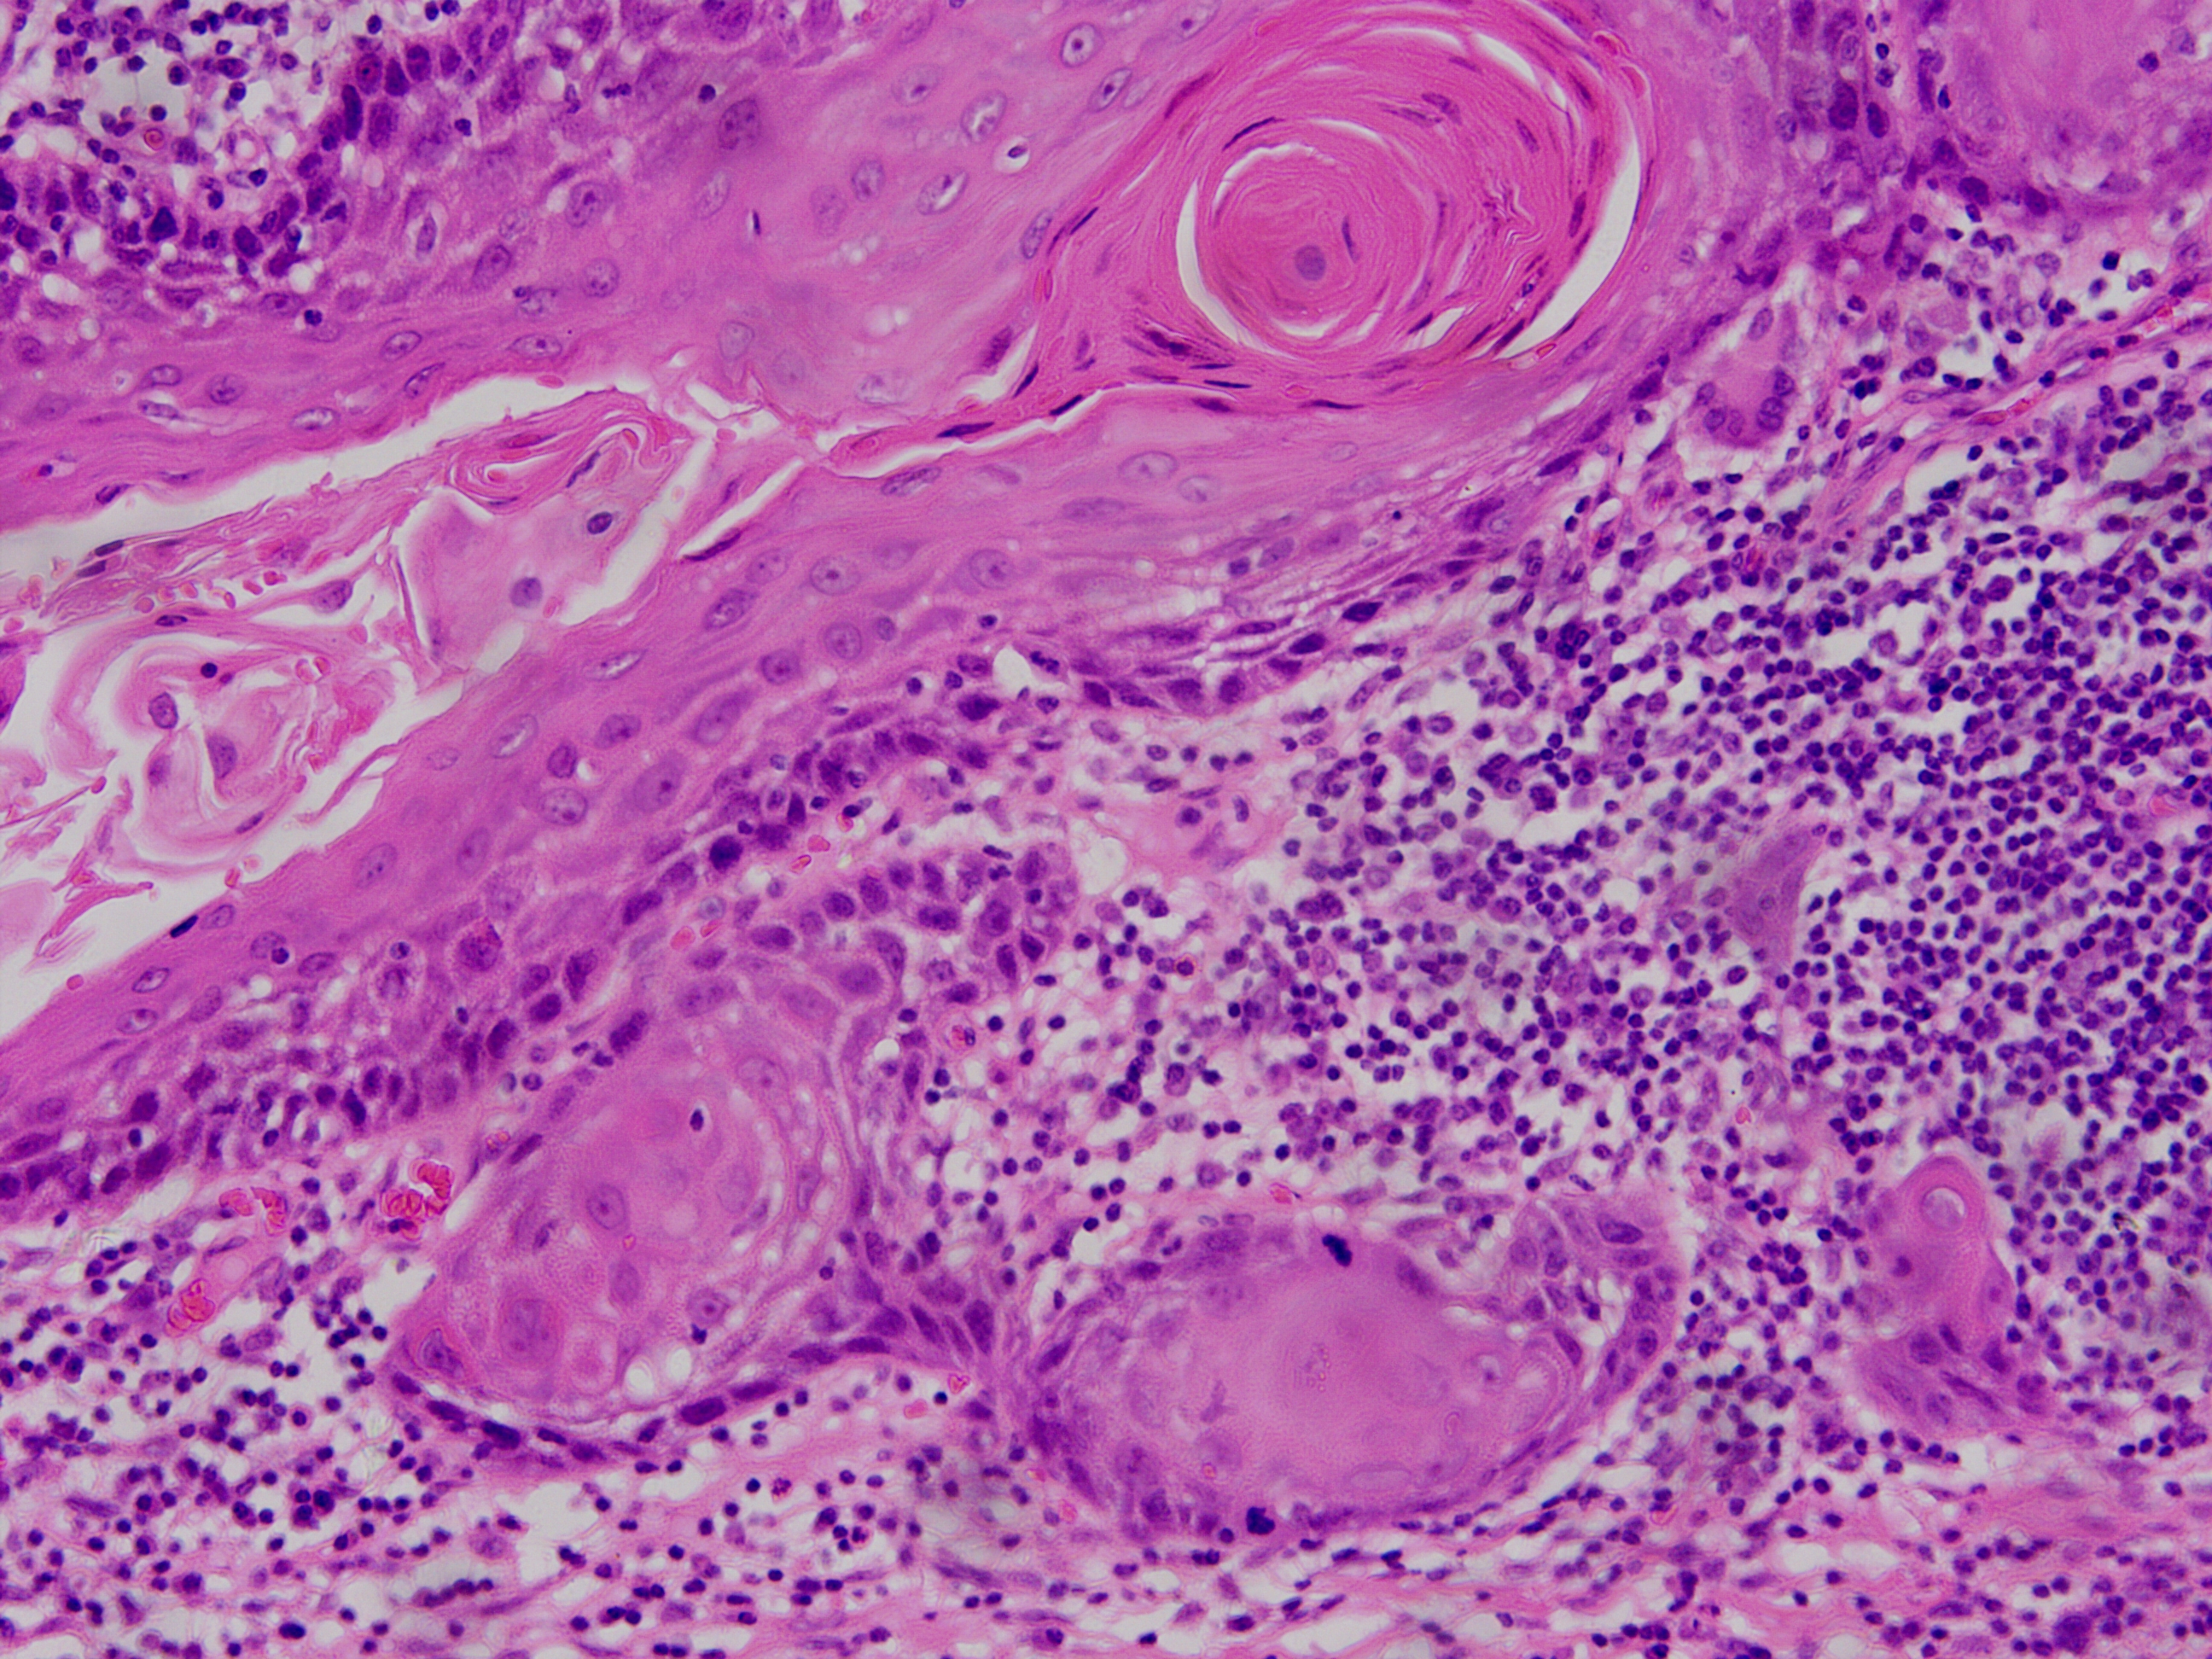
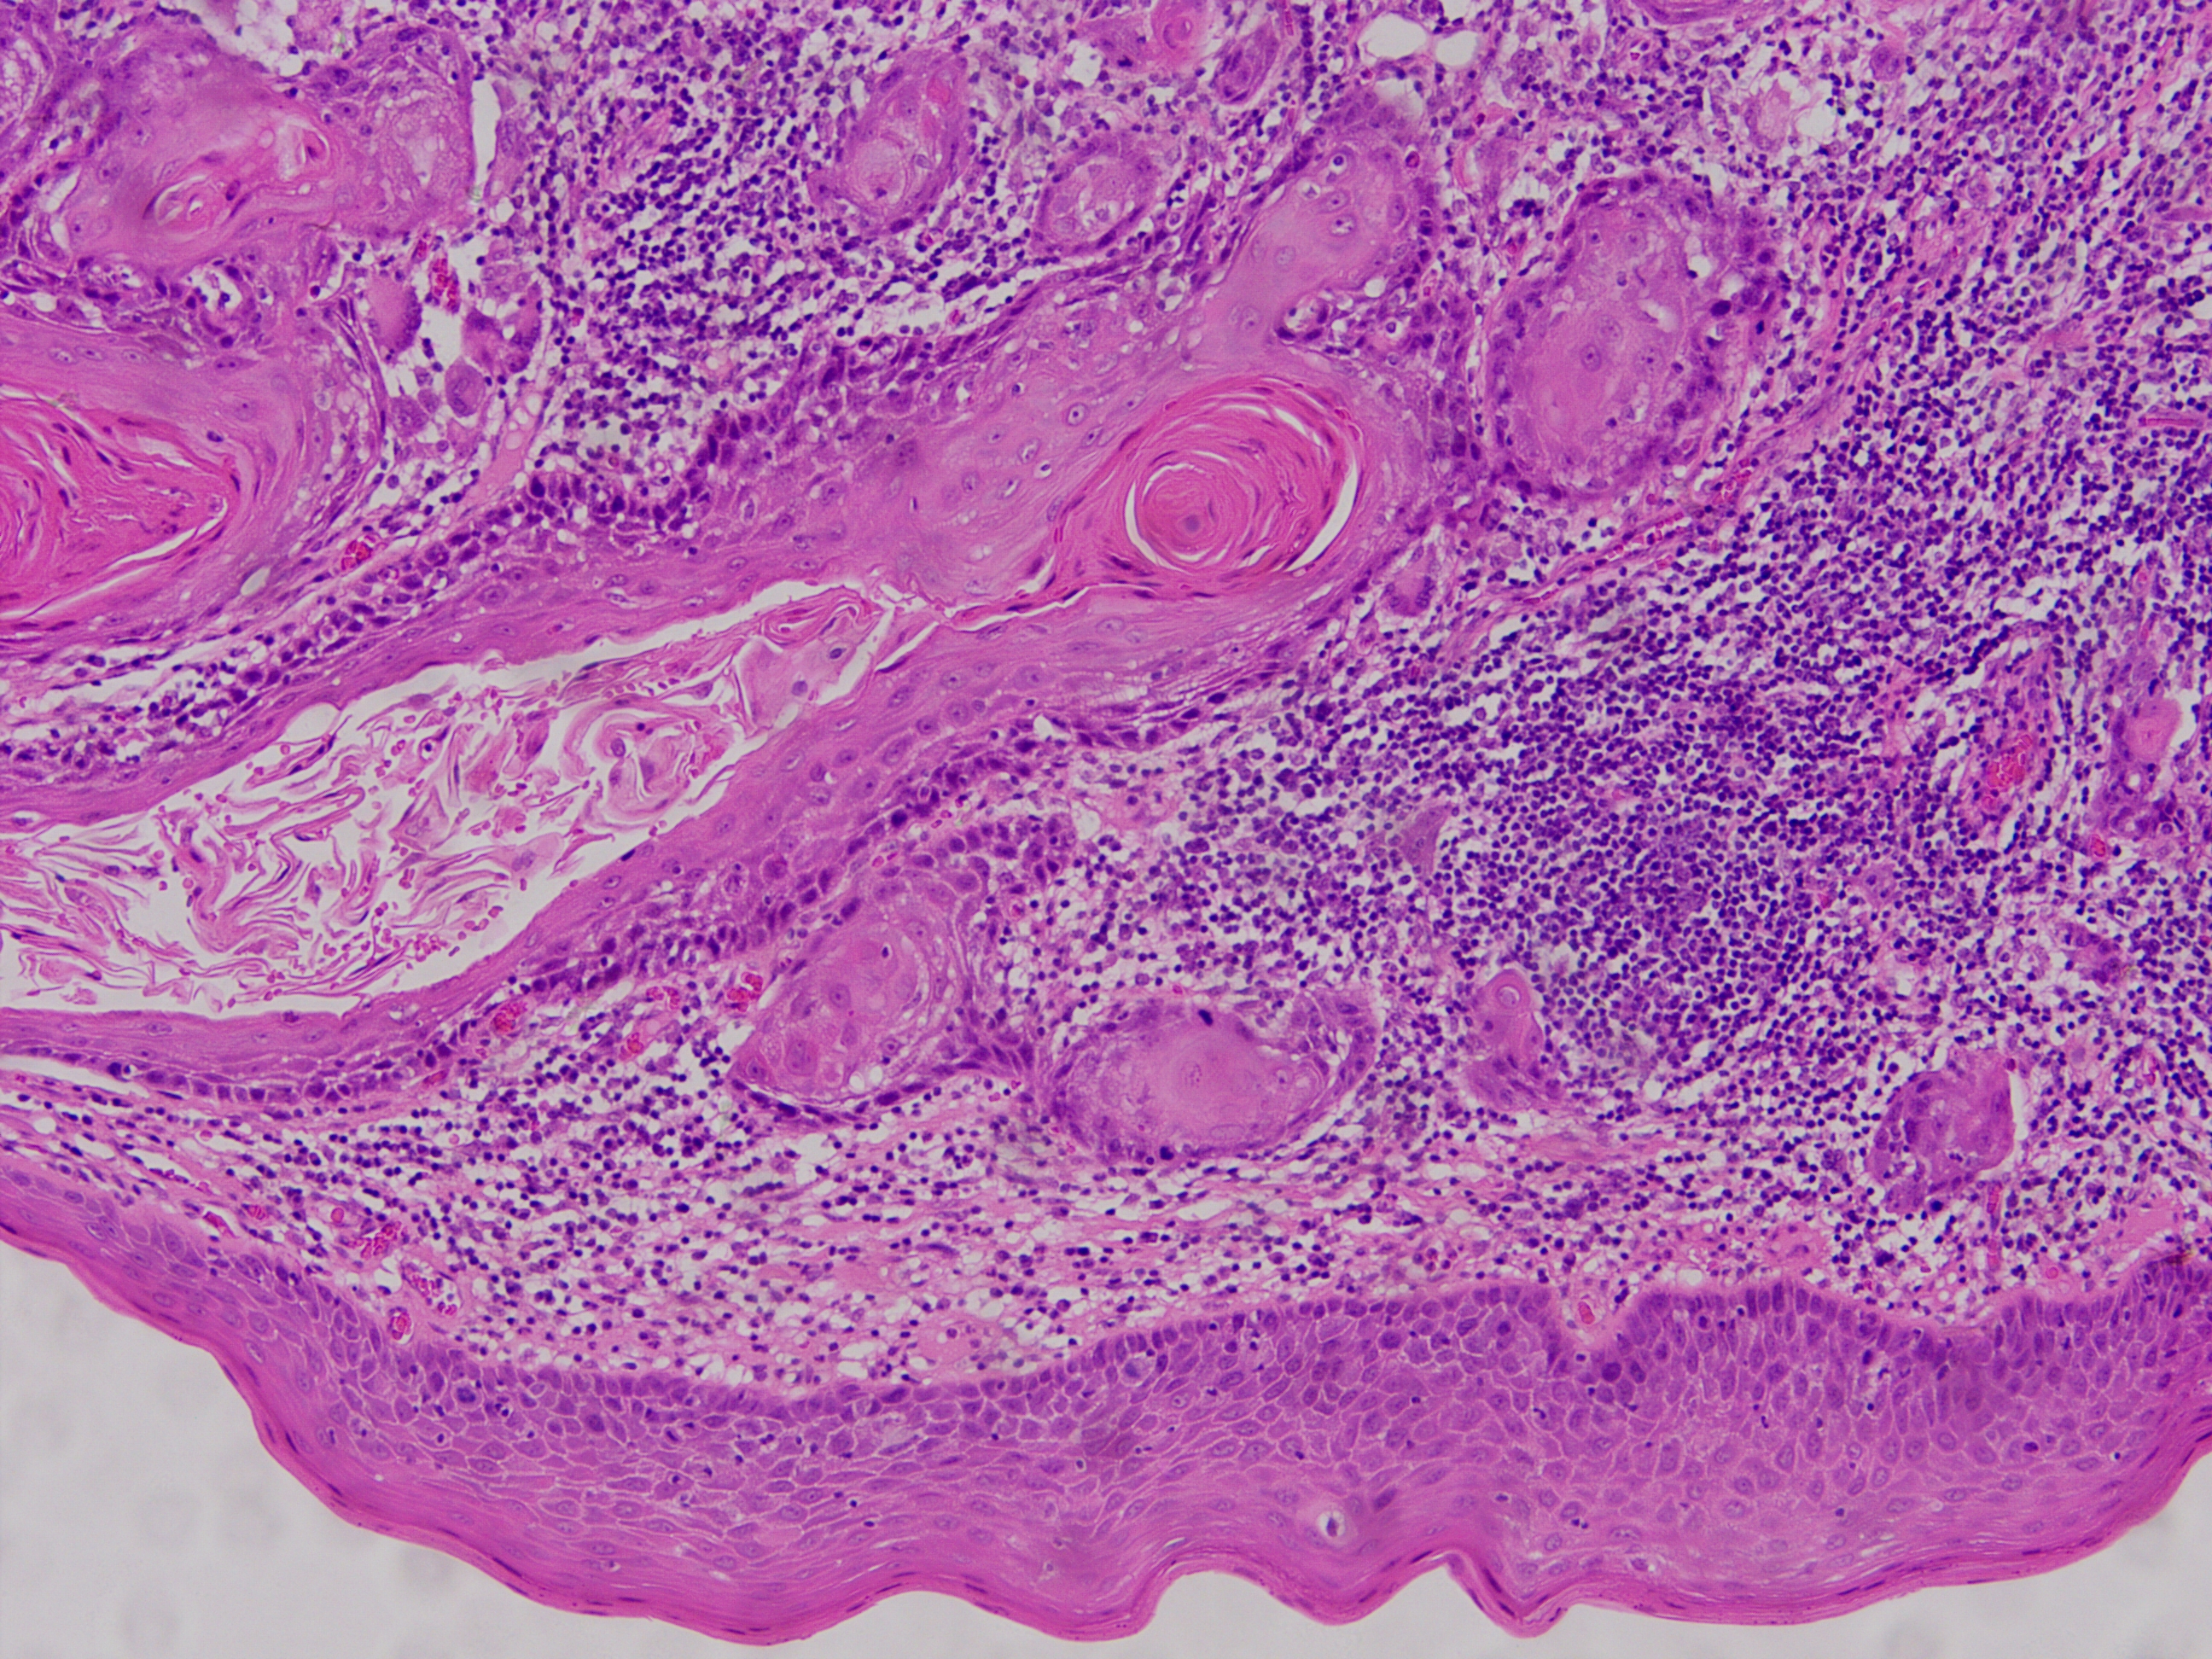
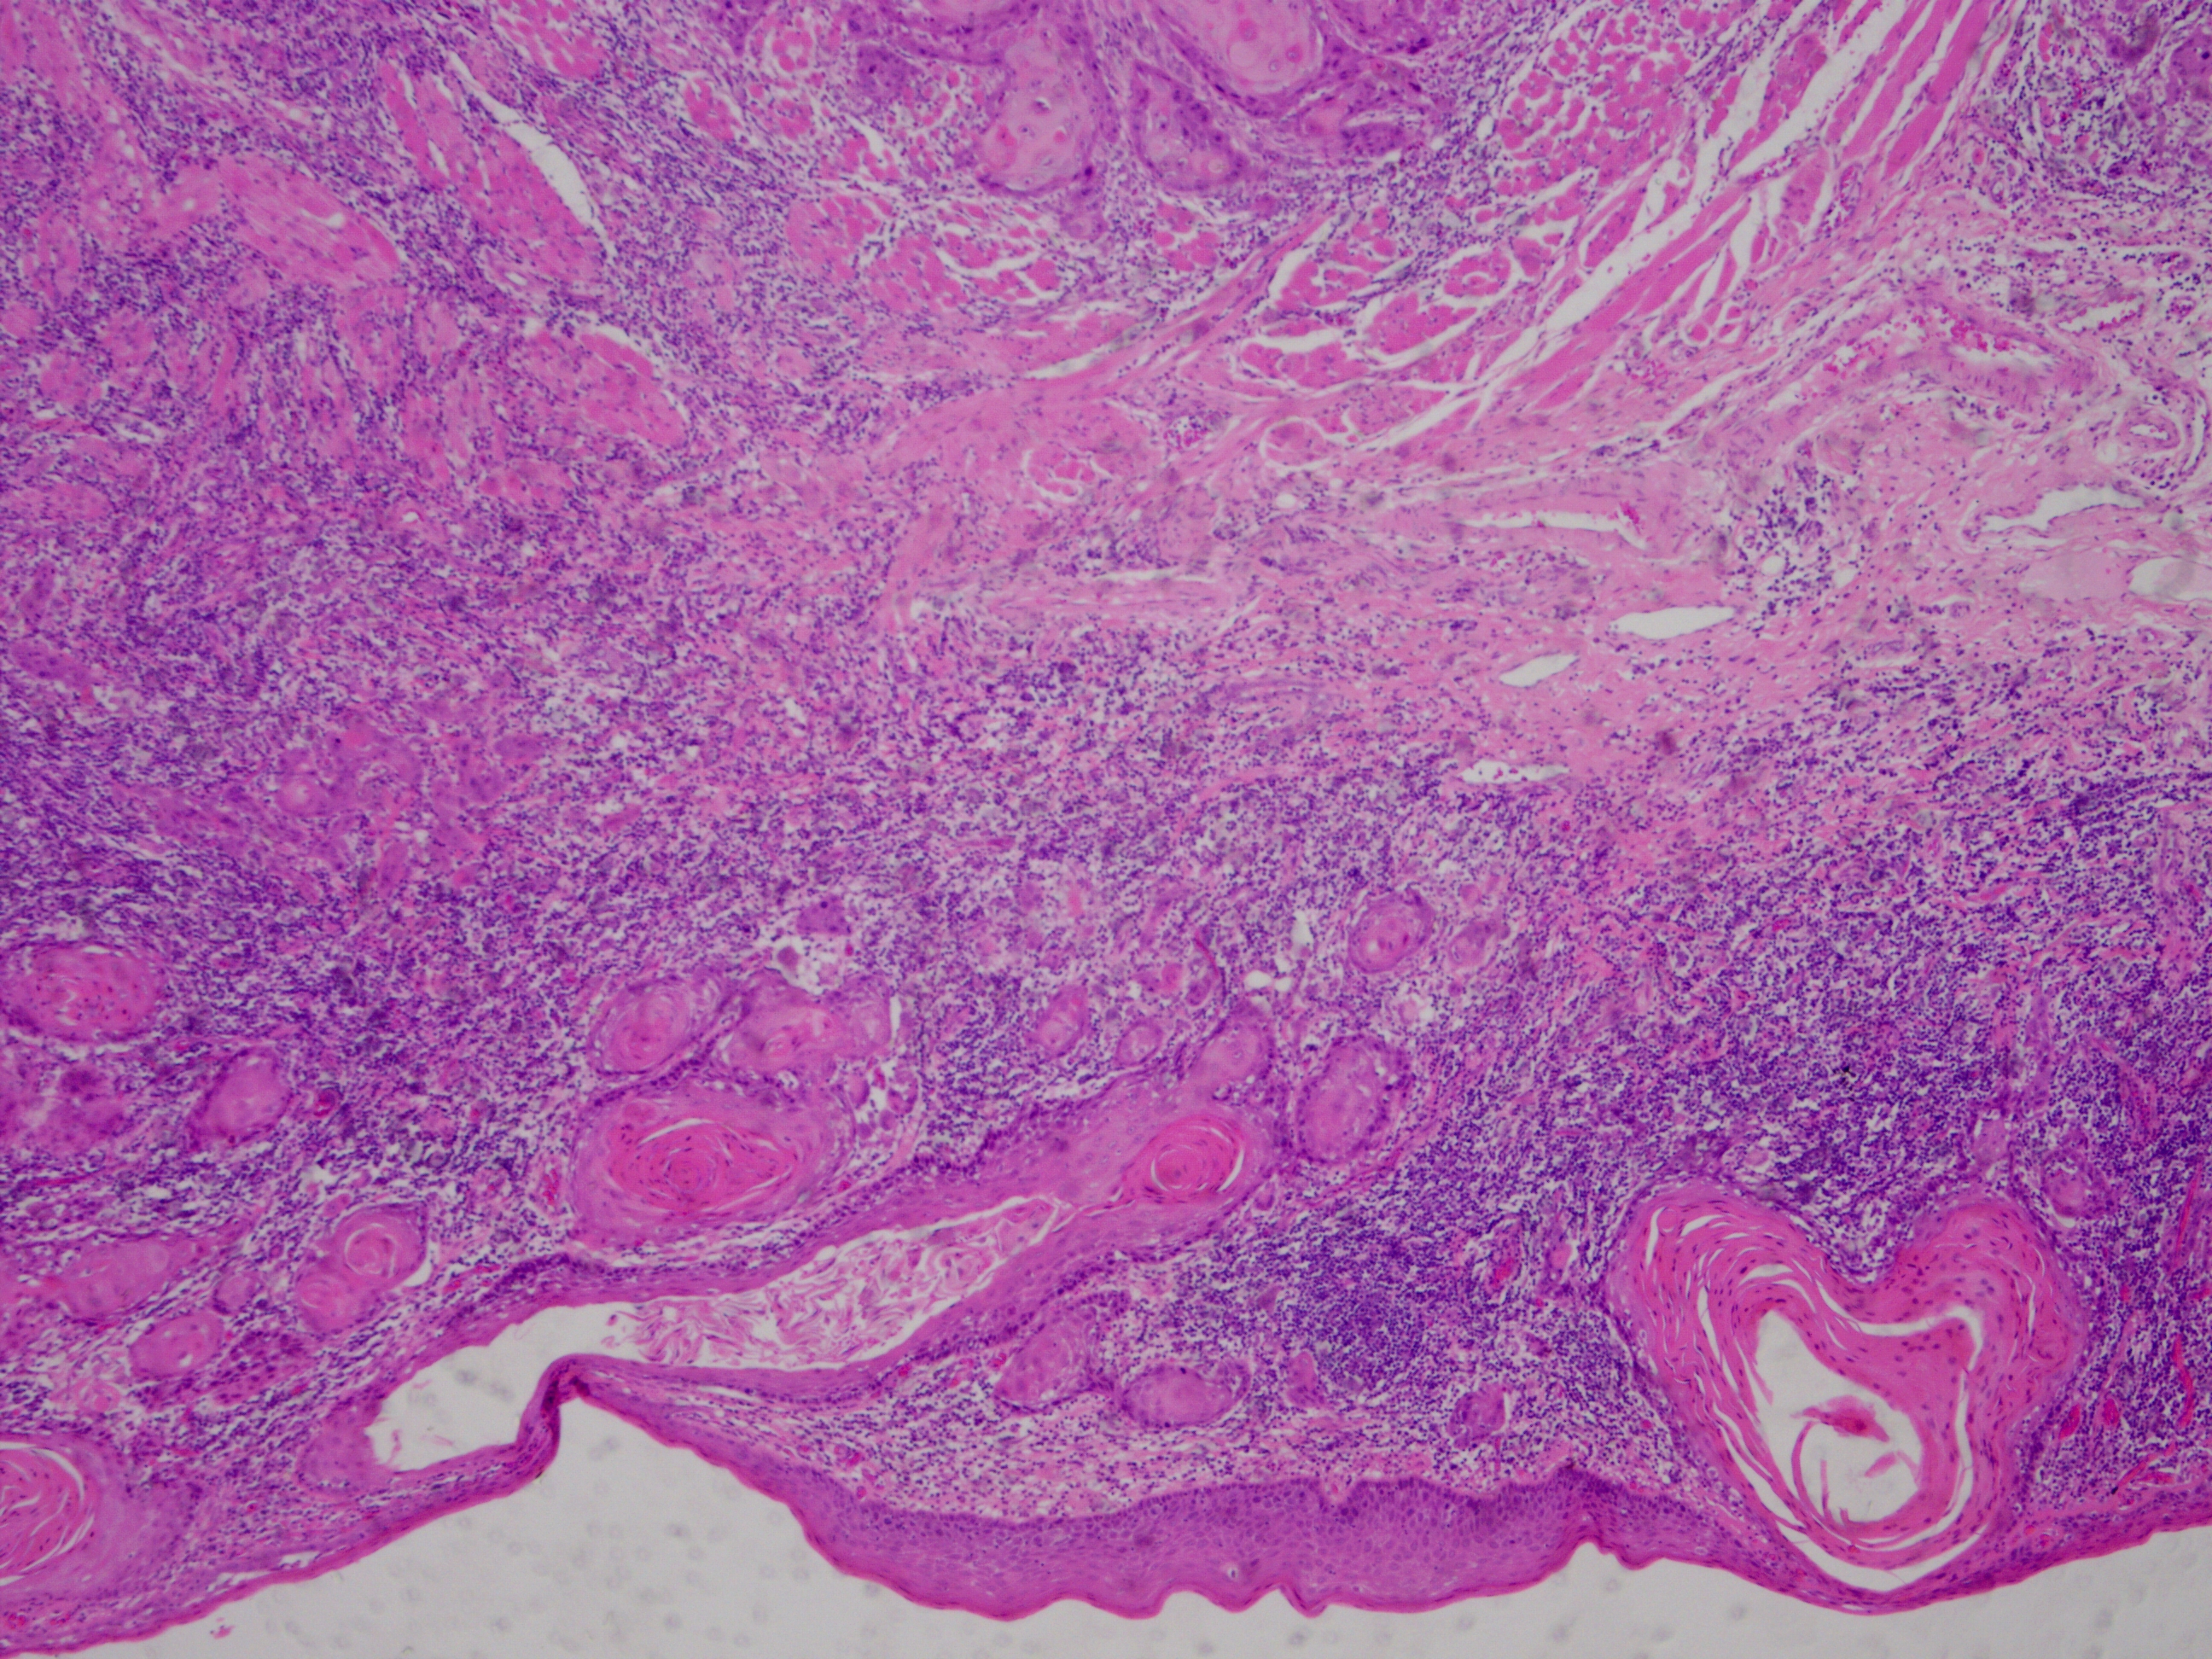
Light microscopy, hematoxylin and eosin stain, tissue from the tongue. In view is the lesion at ×200, ×100 and ×40, in that order.
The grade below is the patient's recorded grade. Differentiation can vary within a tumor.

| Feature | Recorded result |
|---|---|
| Diagnosis | oral squamous cell carcinoma |
| Histologic grade | well differentiated |